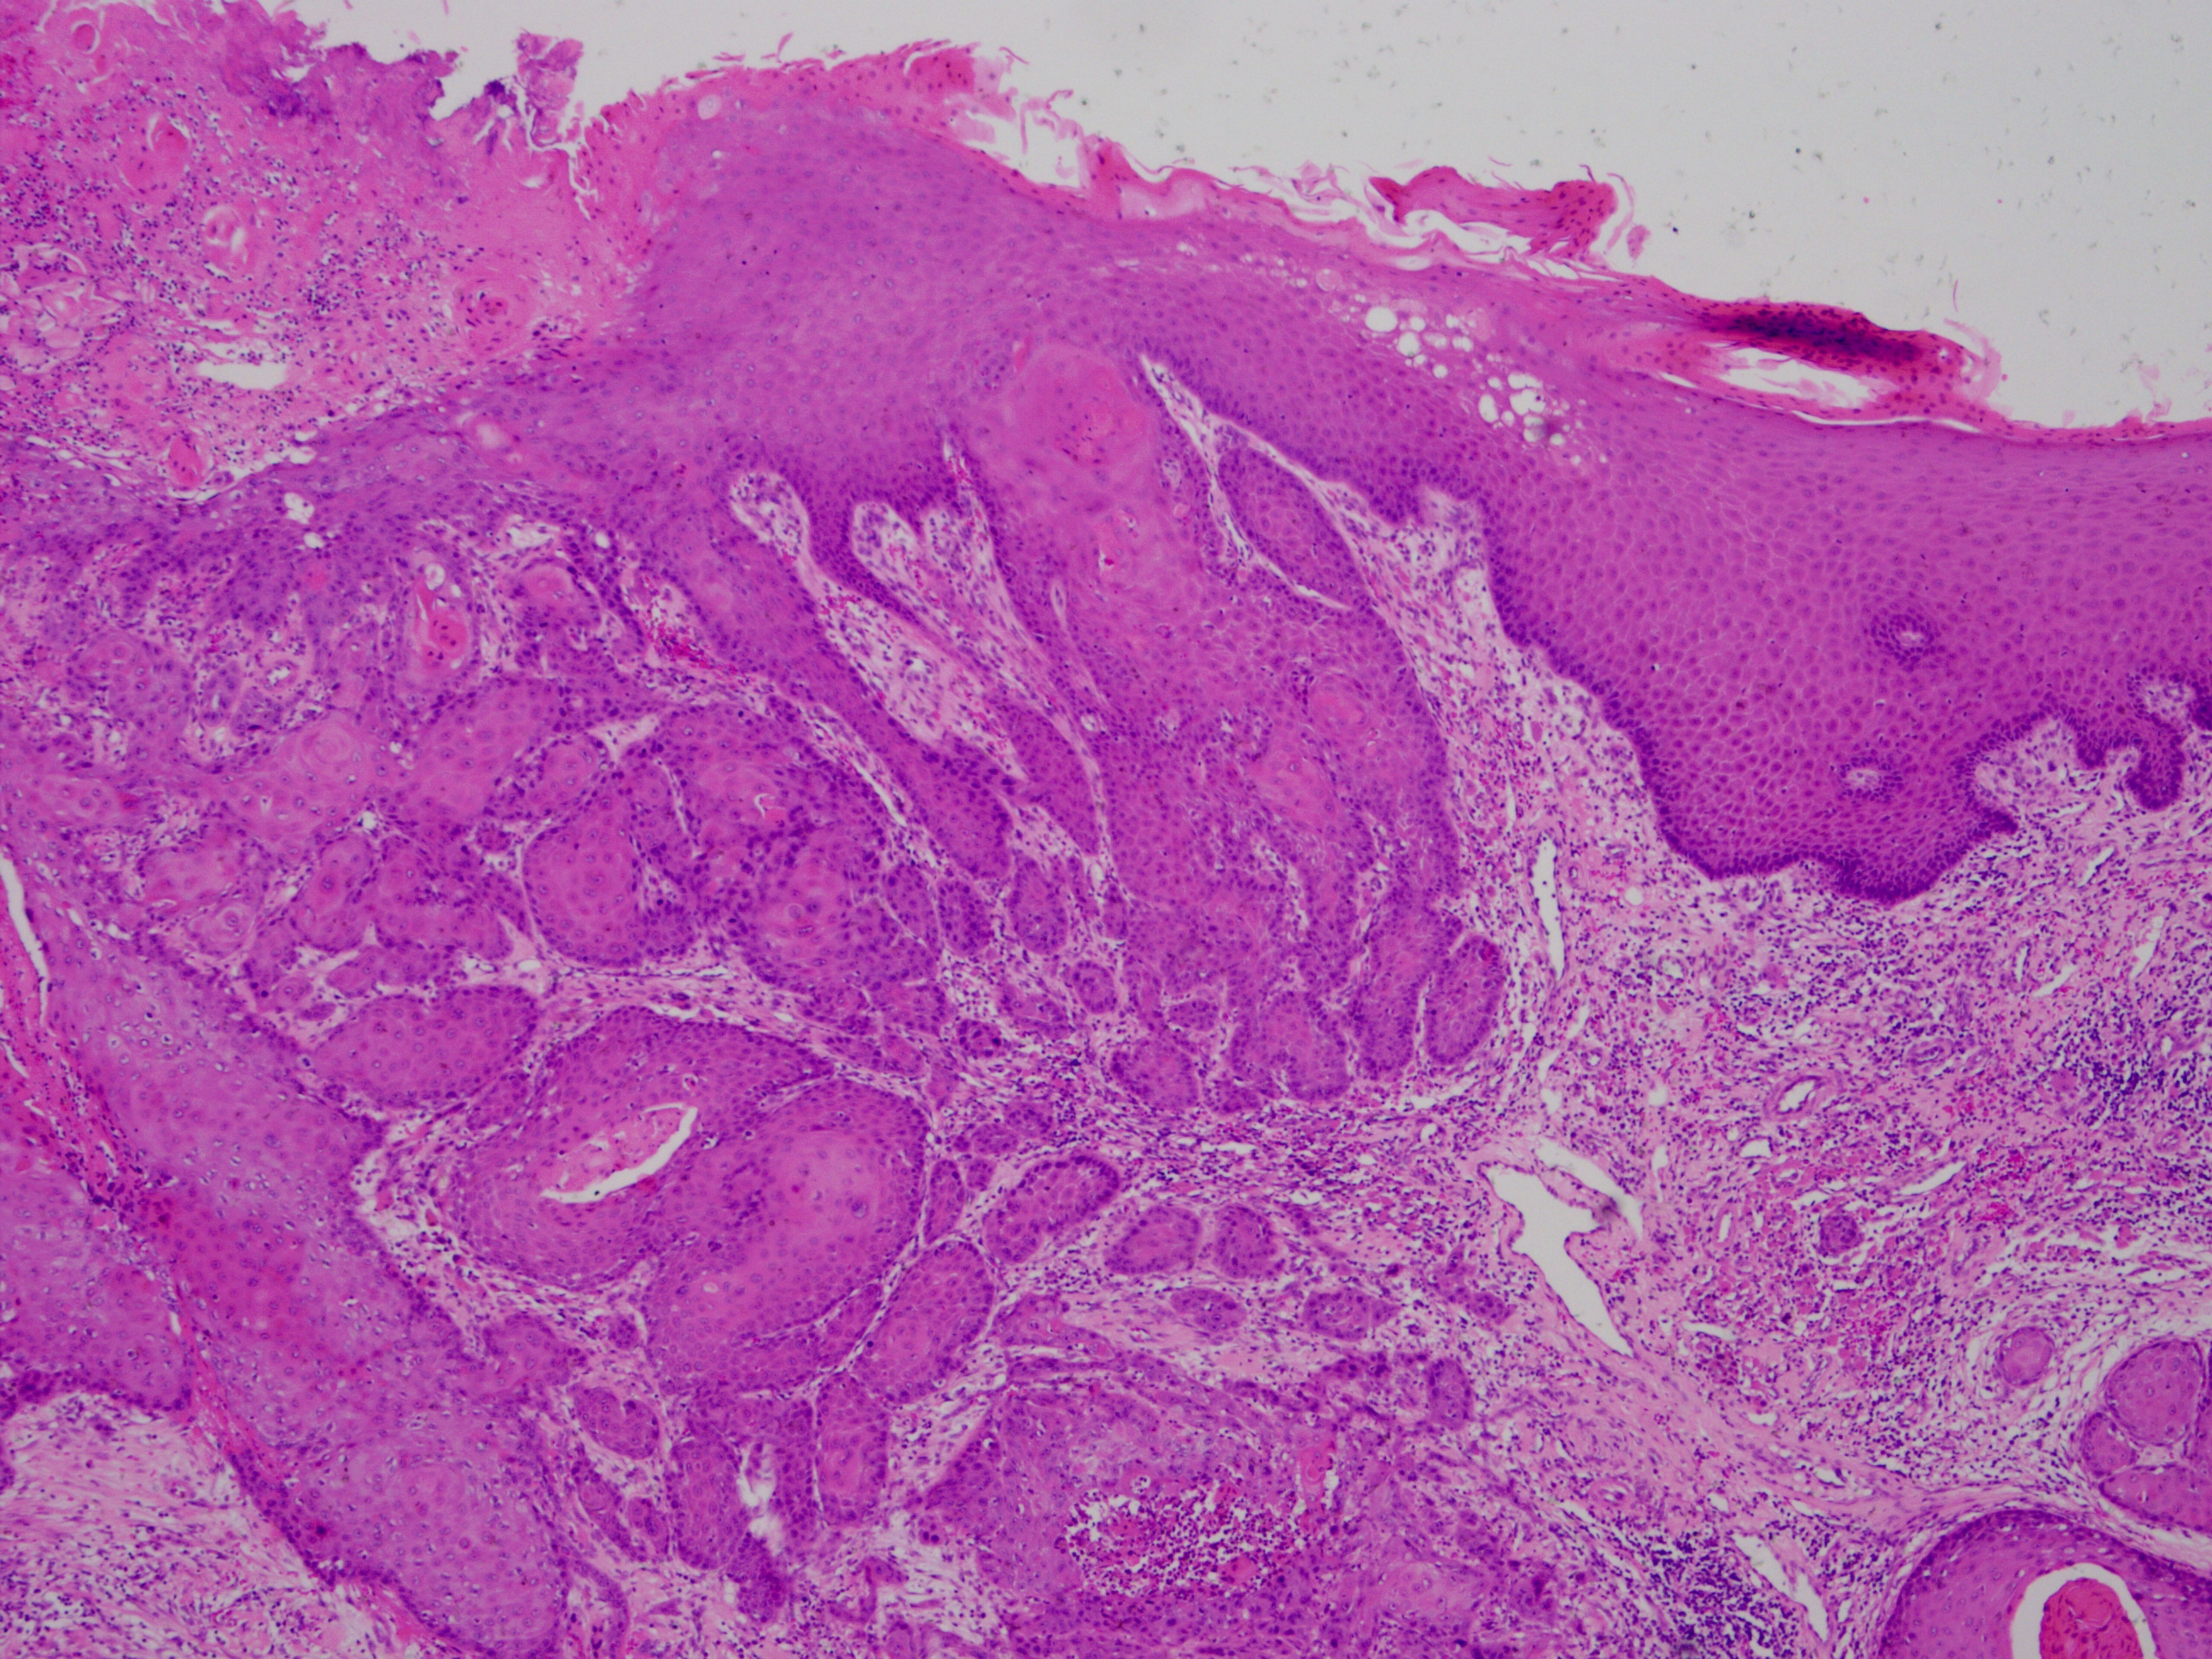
Figure 1. H&E, original magnification ×40.
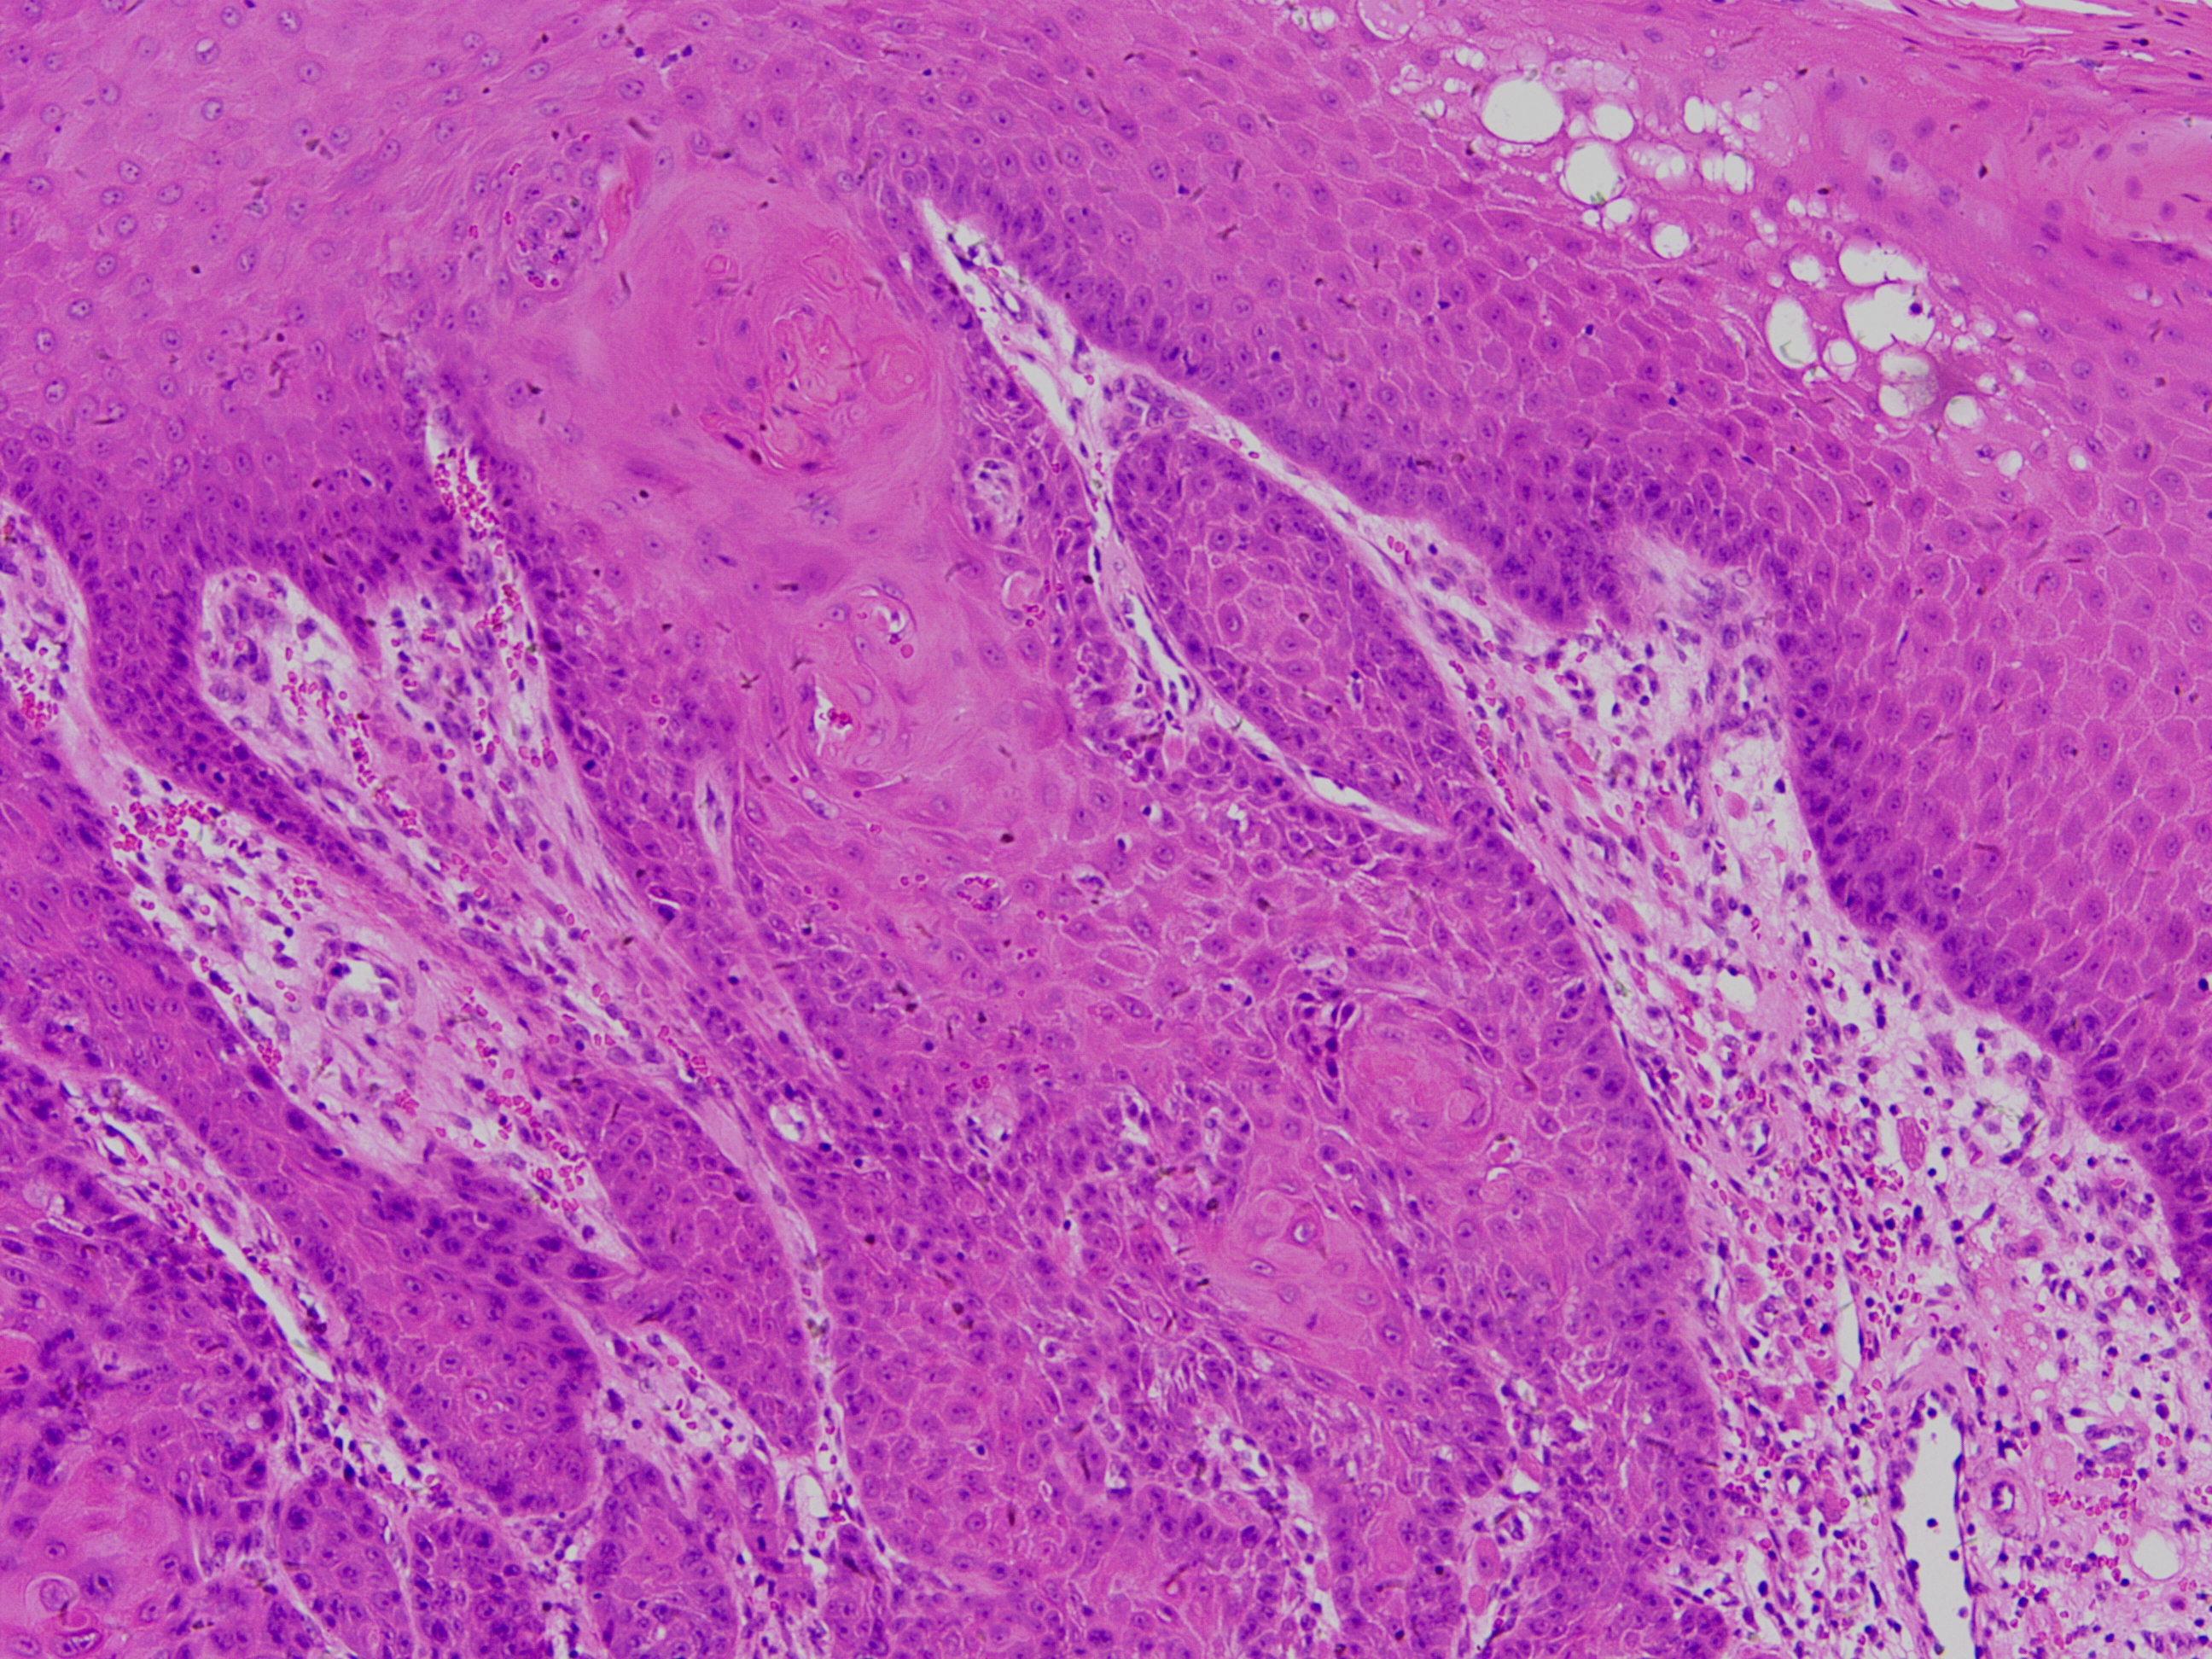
Figure 2. H&E, original magnification ×100.
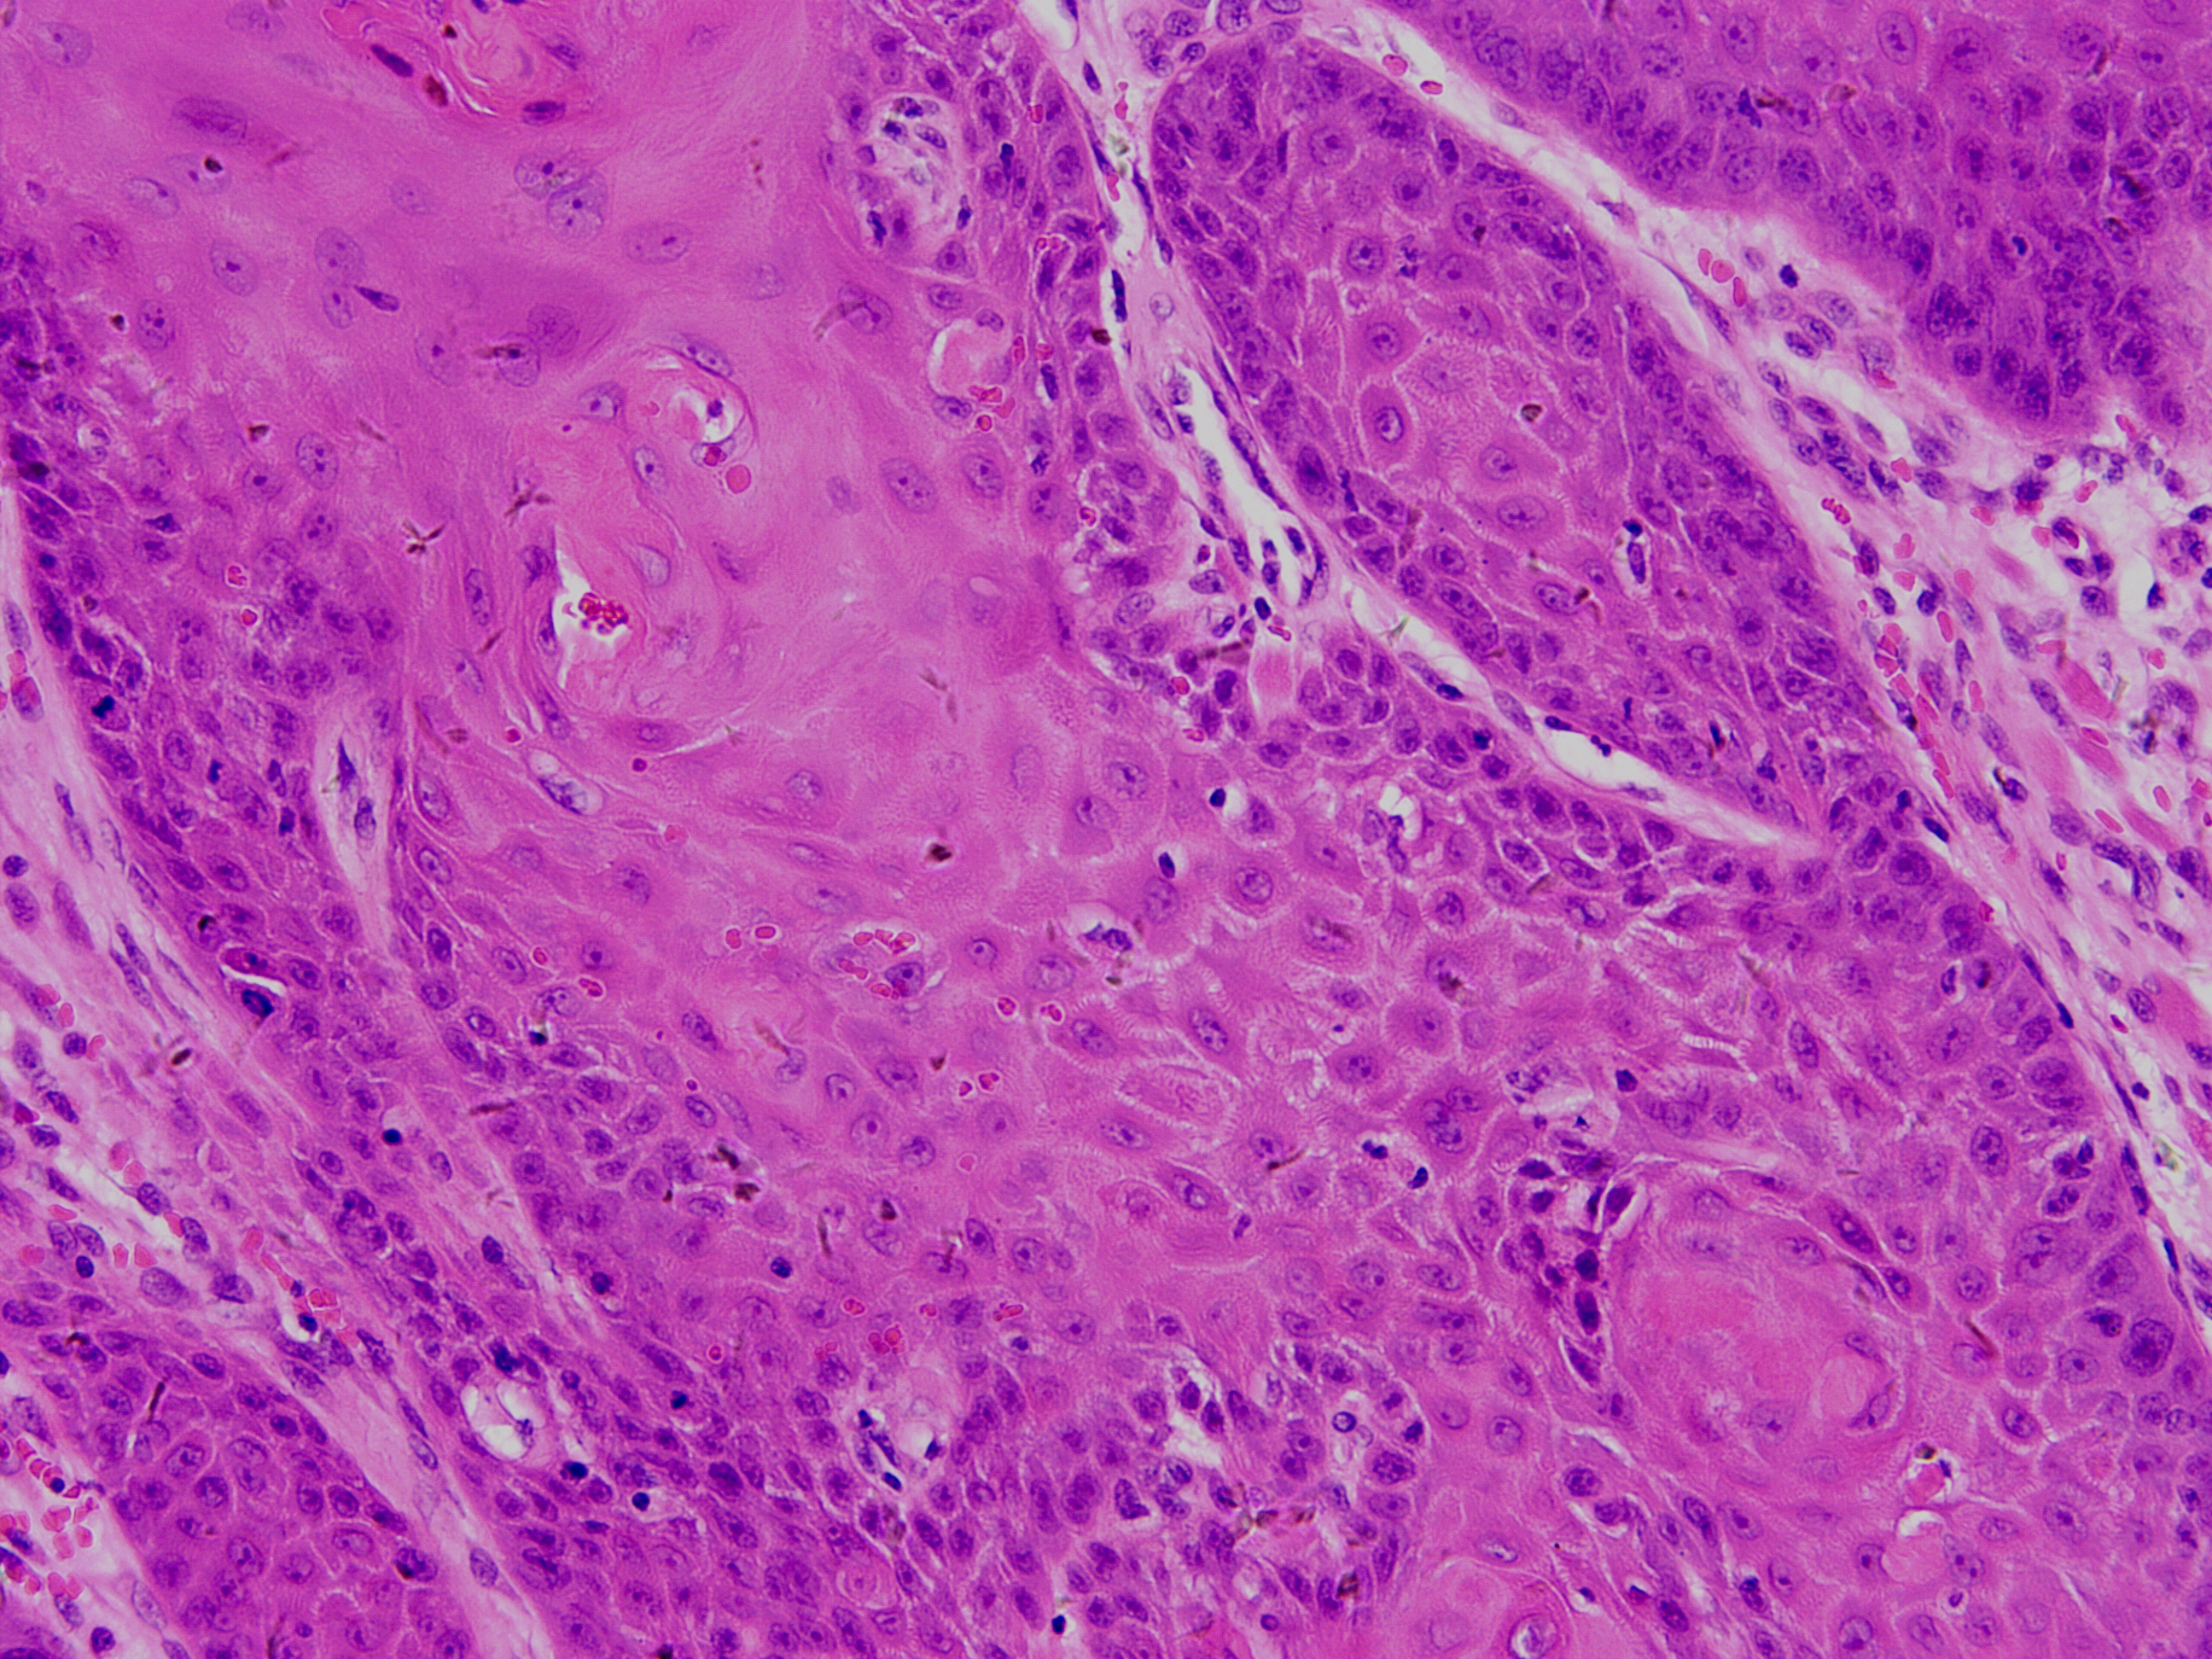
Figure 3. H&E, original magnification ×200.
Hematoxylin and eosin section from the tongue, with the tumor photographed through the microscope.
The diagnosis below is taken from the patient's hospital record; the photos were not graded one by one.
The diagnosis is moderately differentiated oral squamous cell carcinoma.